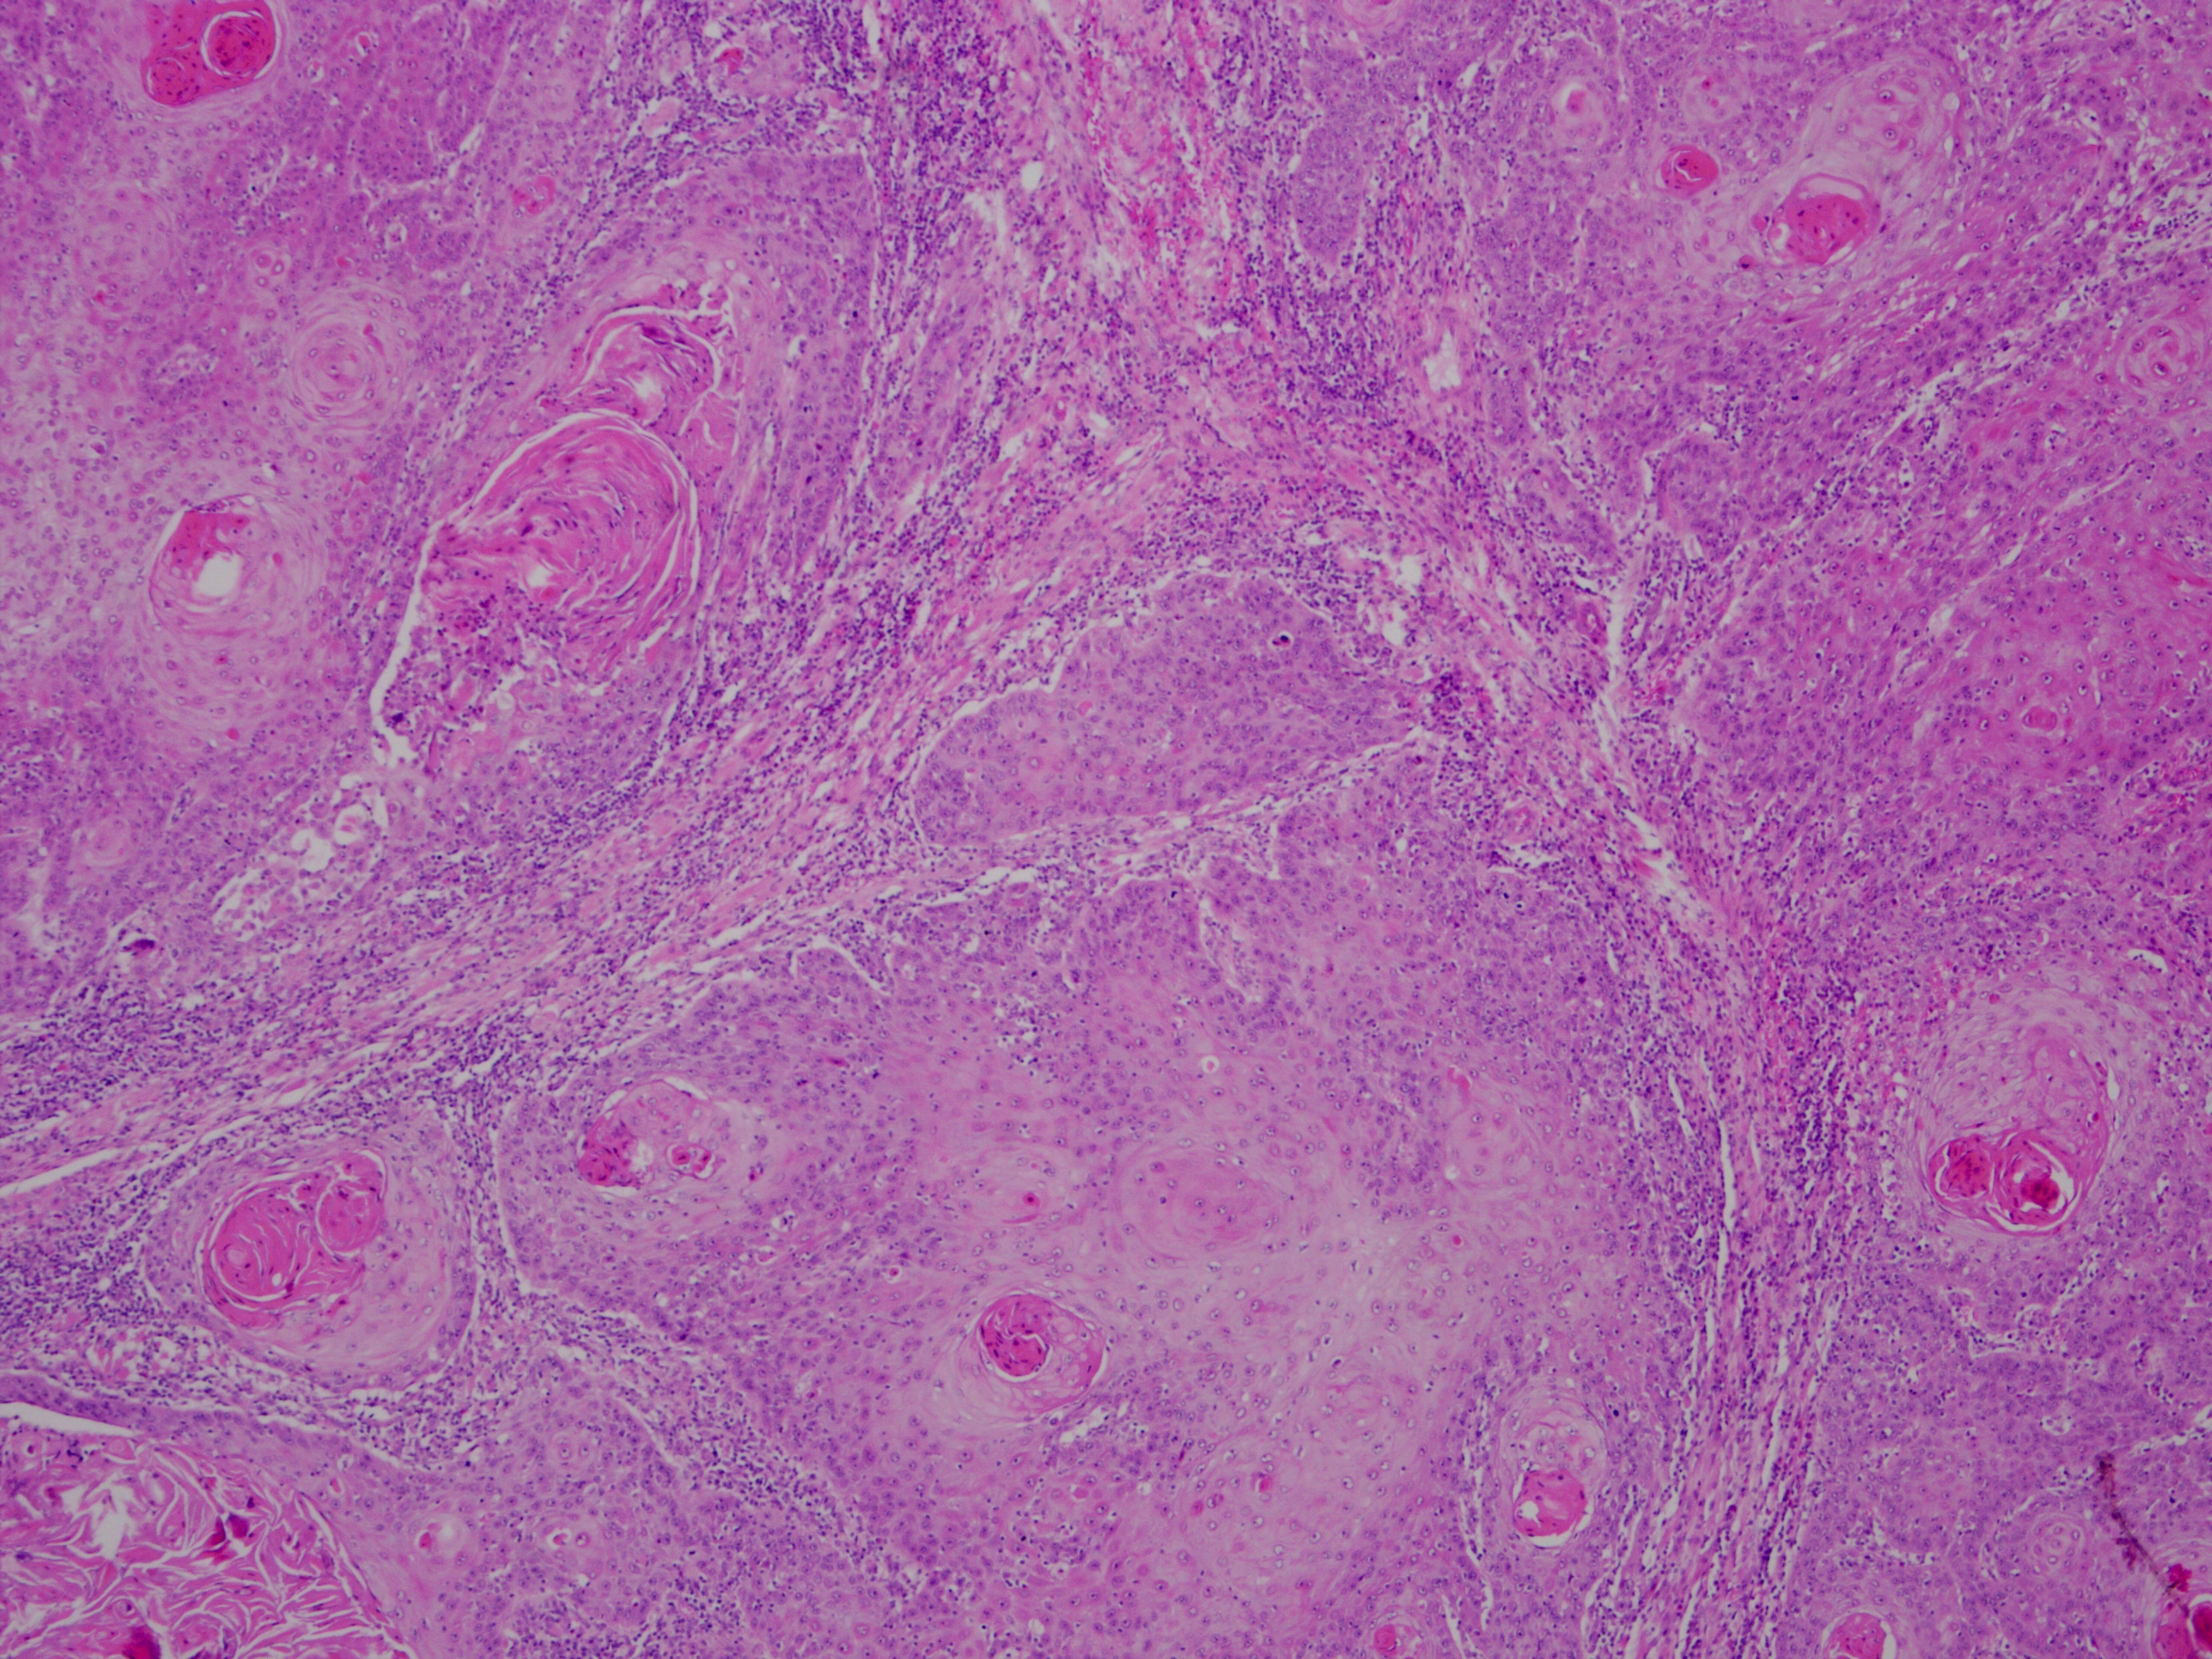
Image 1: H&E stain, ×40.
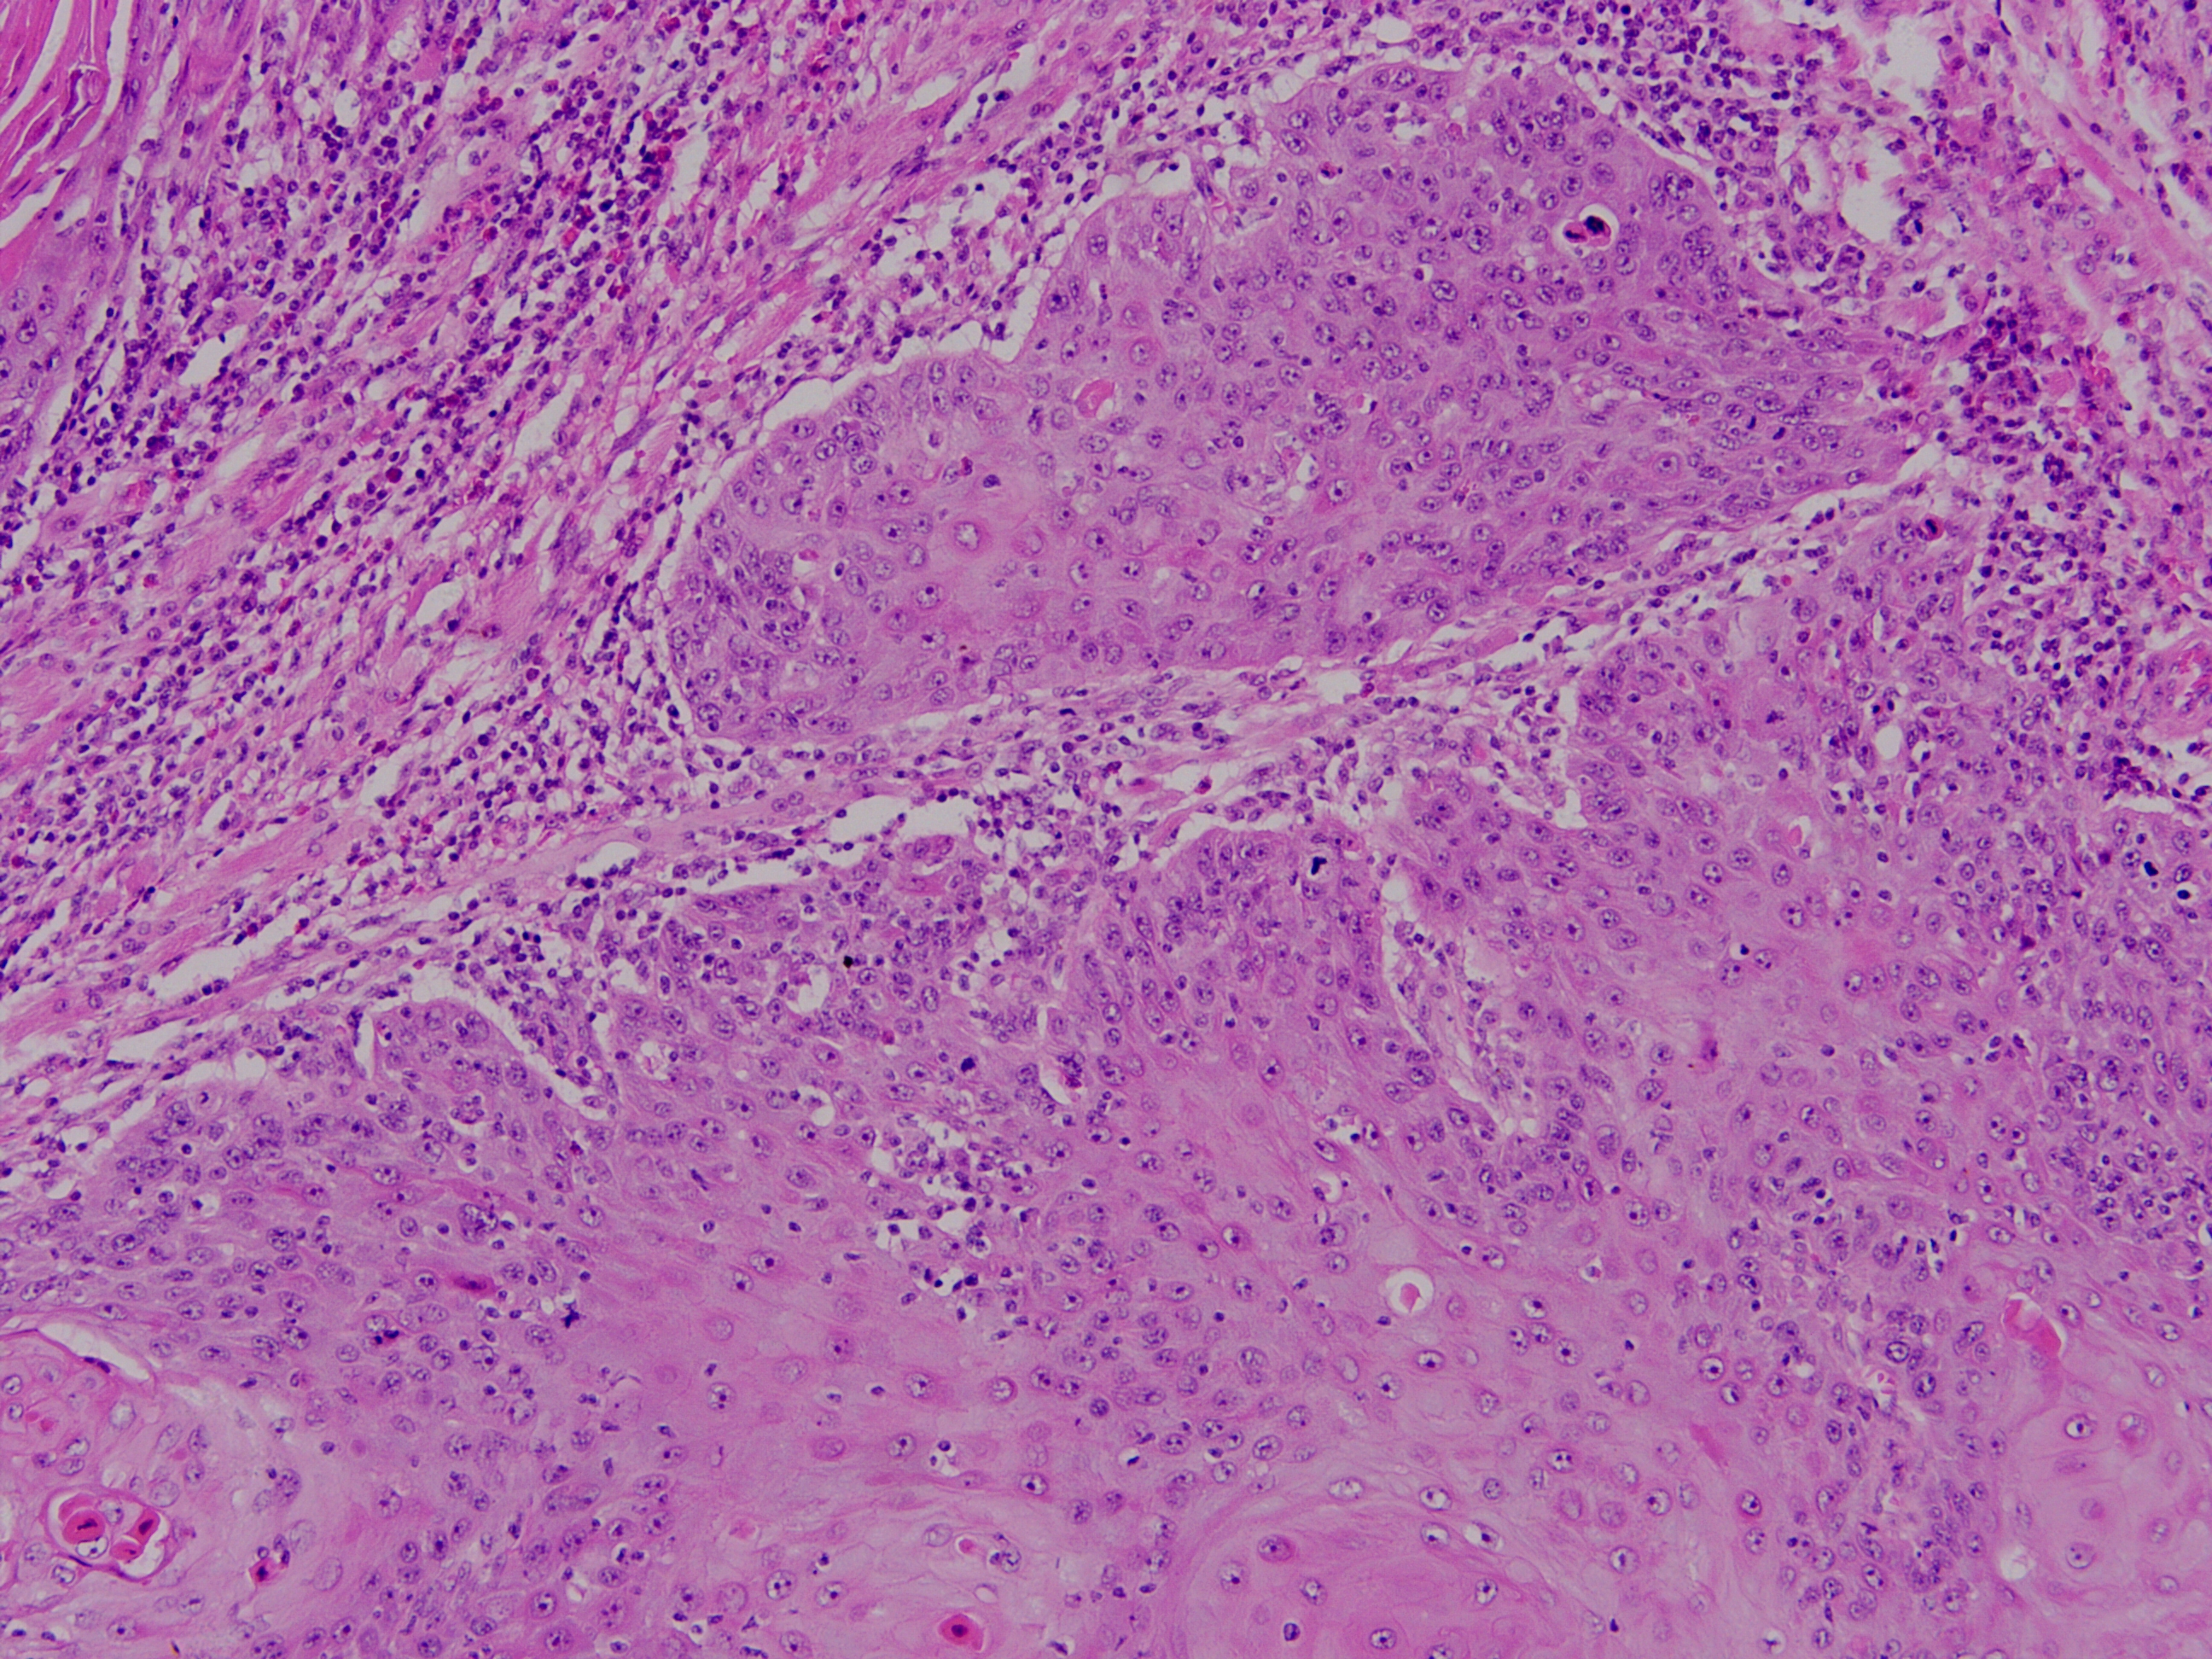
Image 2: H&E stain, ×100.
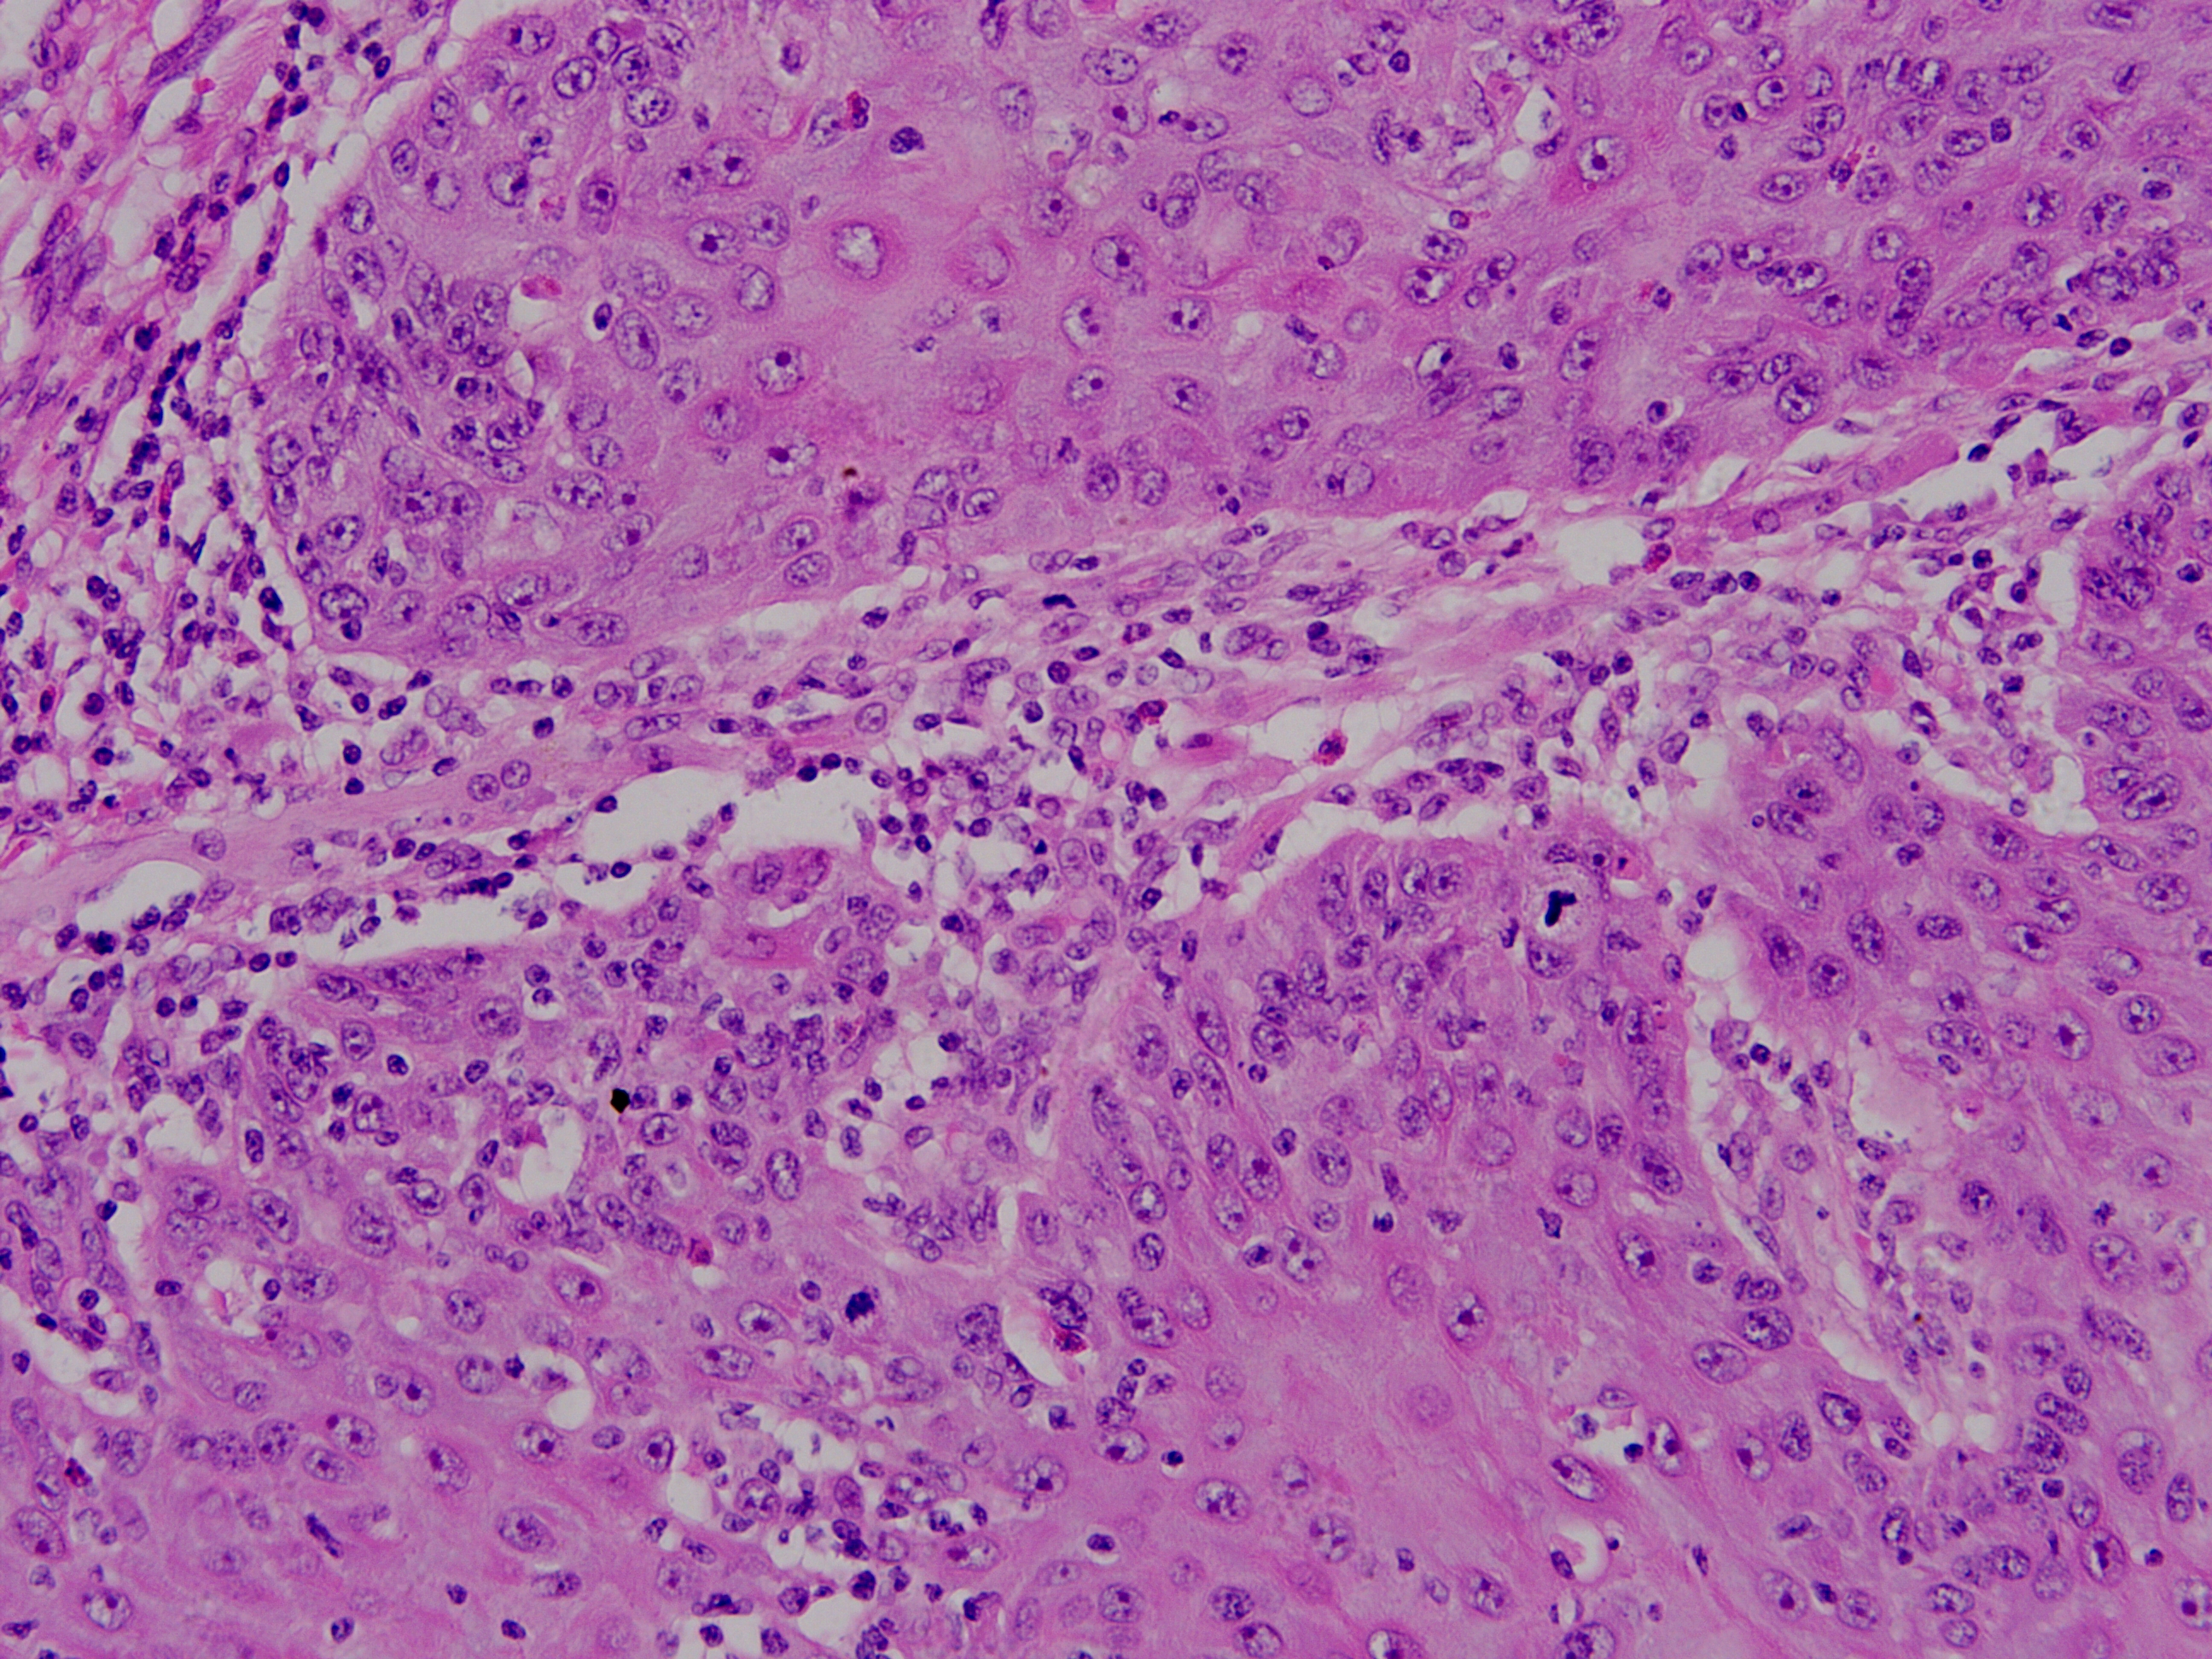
Image 3: H&E stain, ×200.
Formalin-fixed, paraffin-embedded tissue from the oropharynx or palate, stained with H&E; three views of one area from the tumor core.
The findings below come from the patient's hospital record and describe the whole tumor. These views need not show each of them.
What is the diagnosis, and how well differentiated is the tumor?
Squamous cell carcinoma, moderately differentiated.
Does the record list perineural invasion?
No, none was recorded.
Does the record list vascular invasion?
No.
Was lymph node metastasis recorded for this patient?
Yes, this was recorded.
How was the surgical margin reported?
Negative.